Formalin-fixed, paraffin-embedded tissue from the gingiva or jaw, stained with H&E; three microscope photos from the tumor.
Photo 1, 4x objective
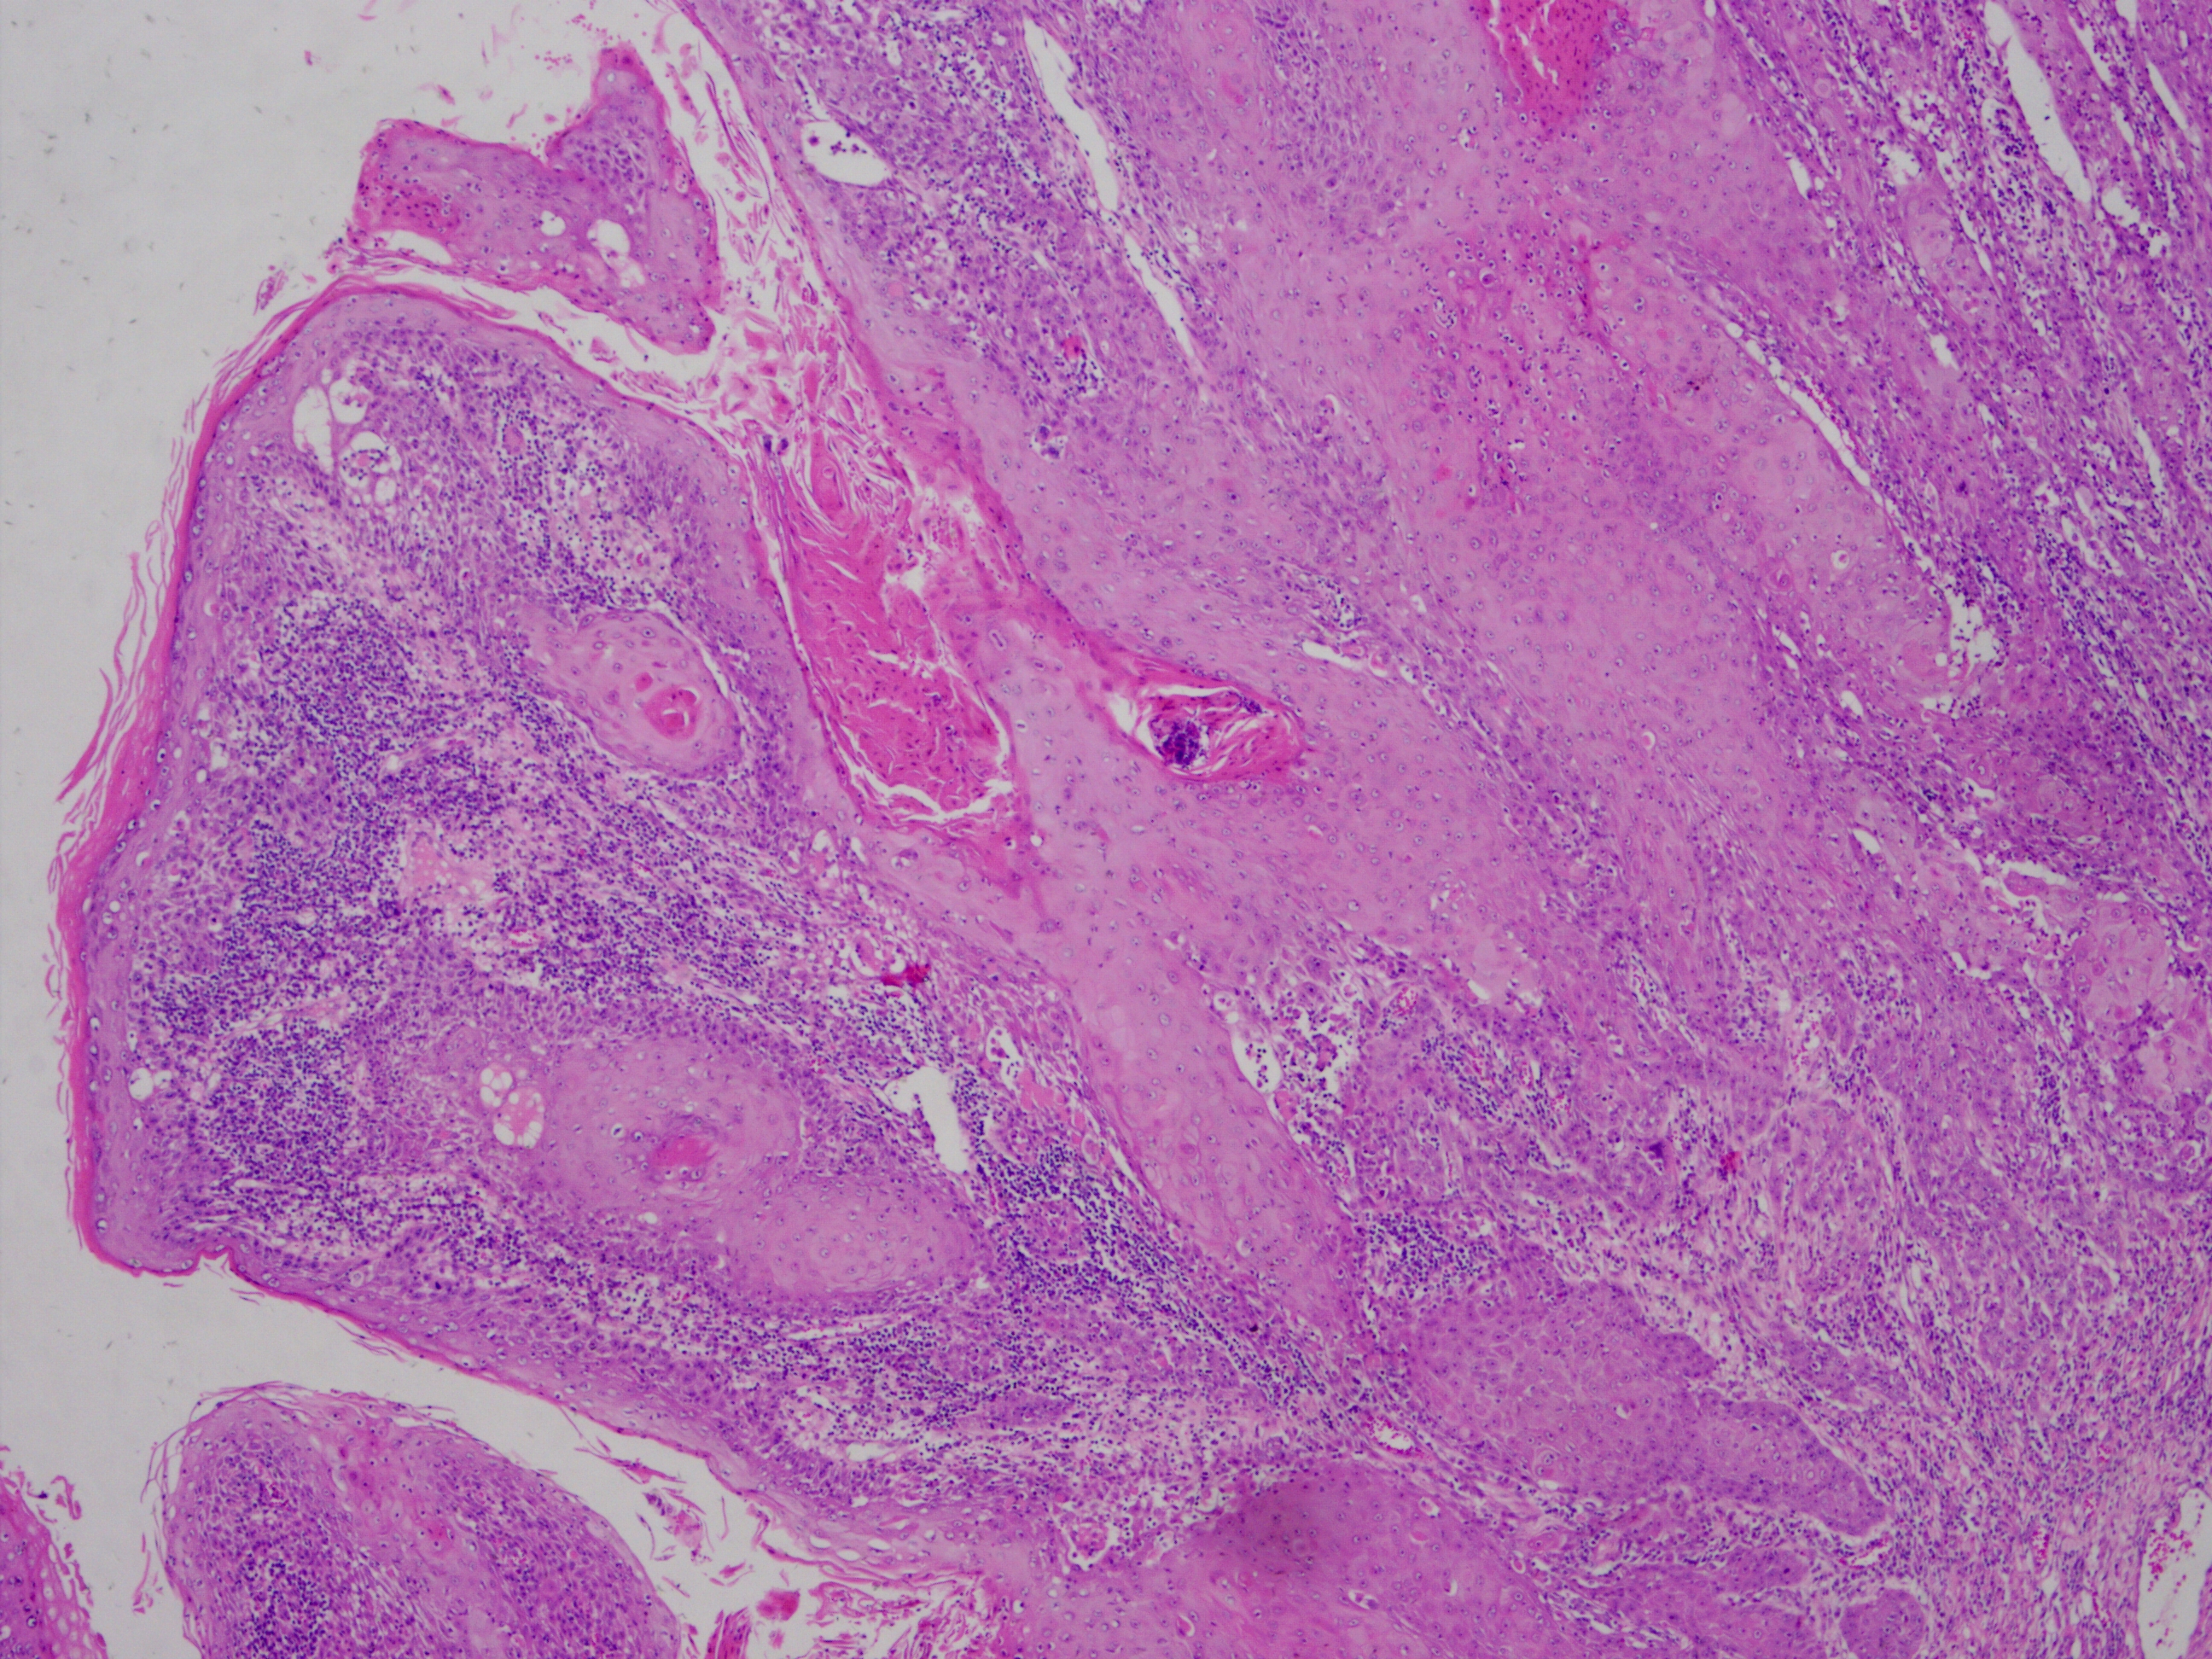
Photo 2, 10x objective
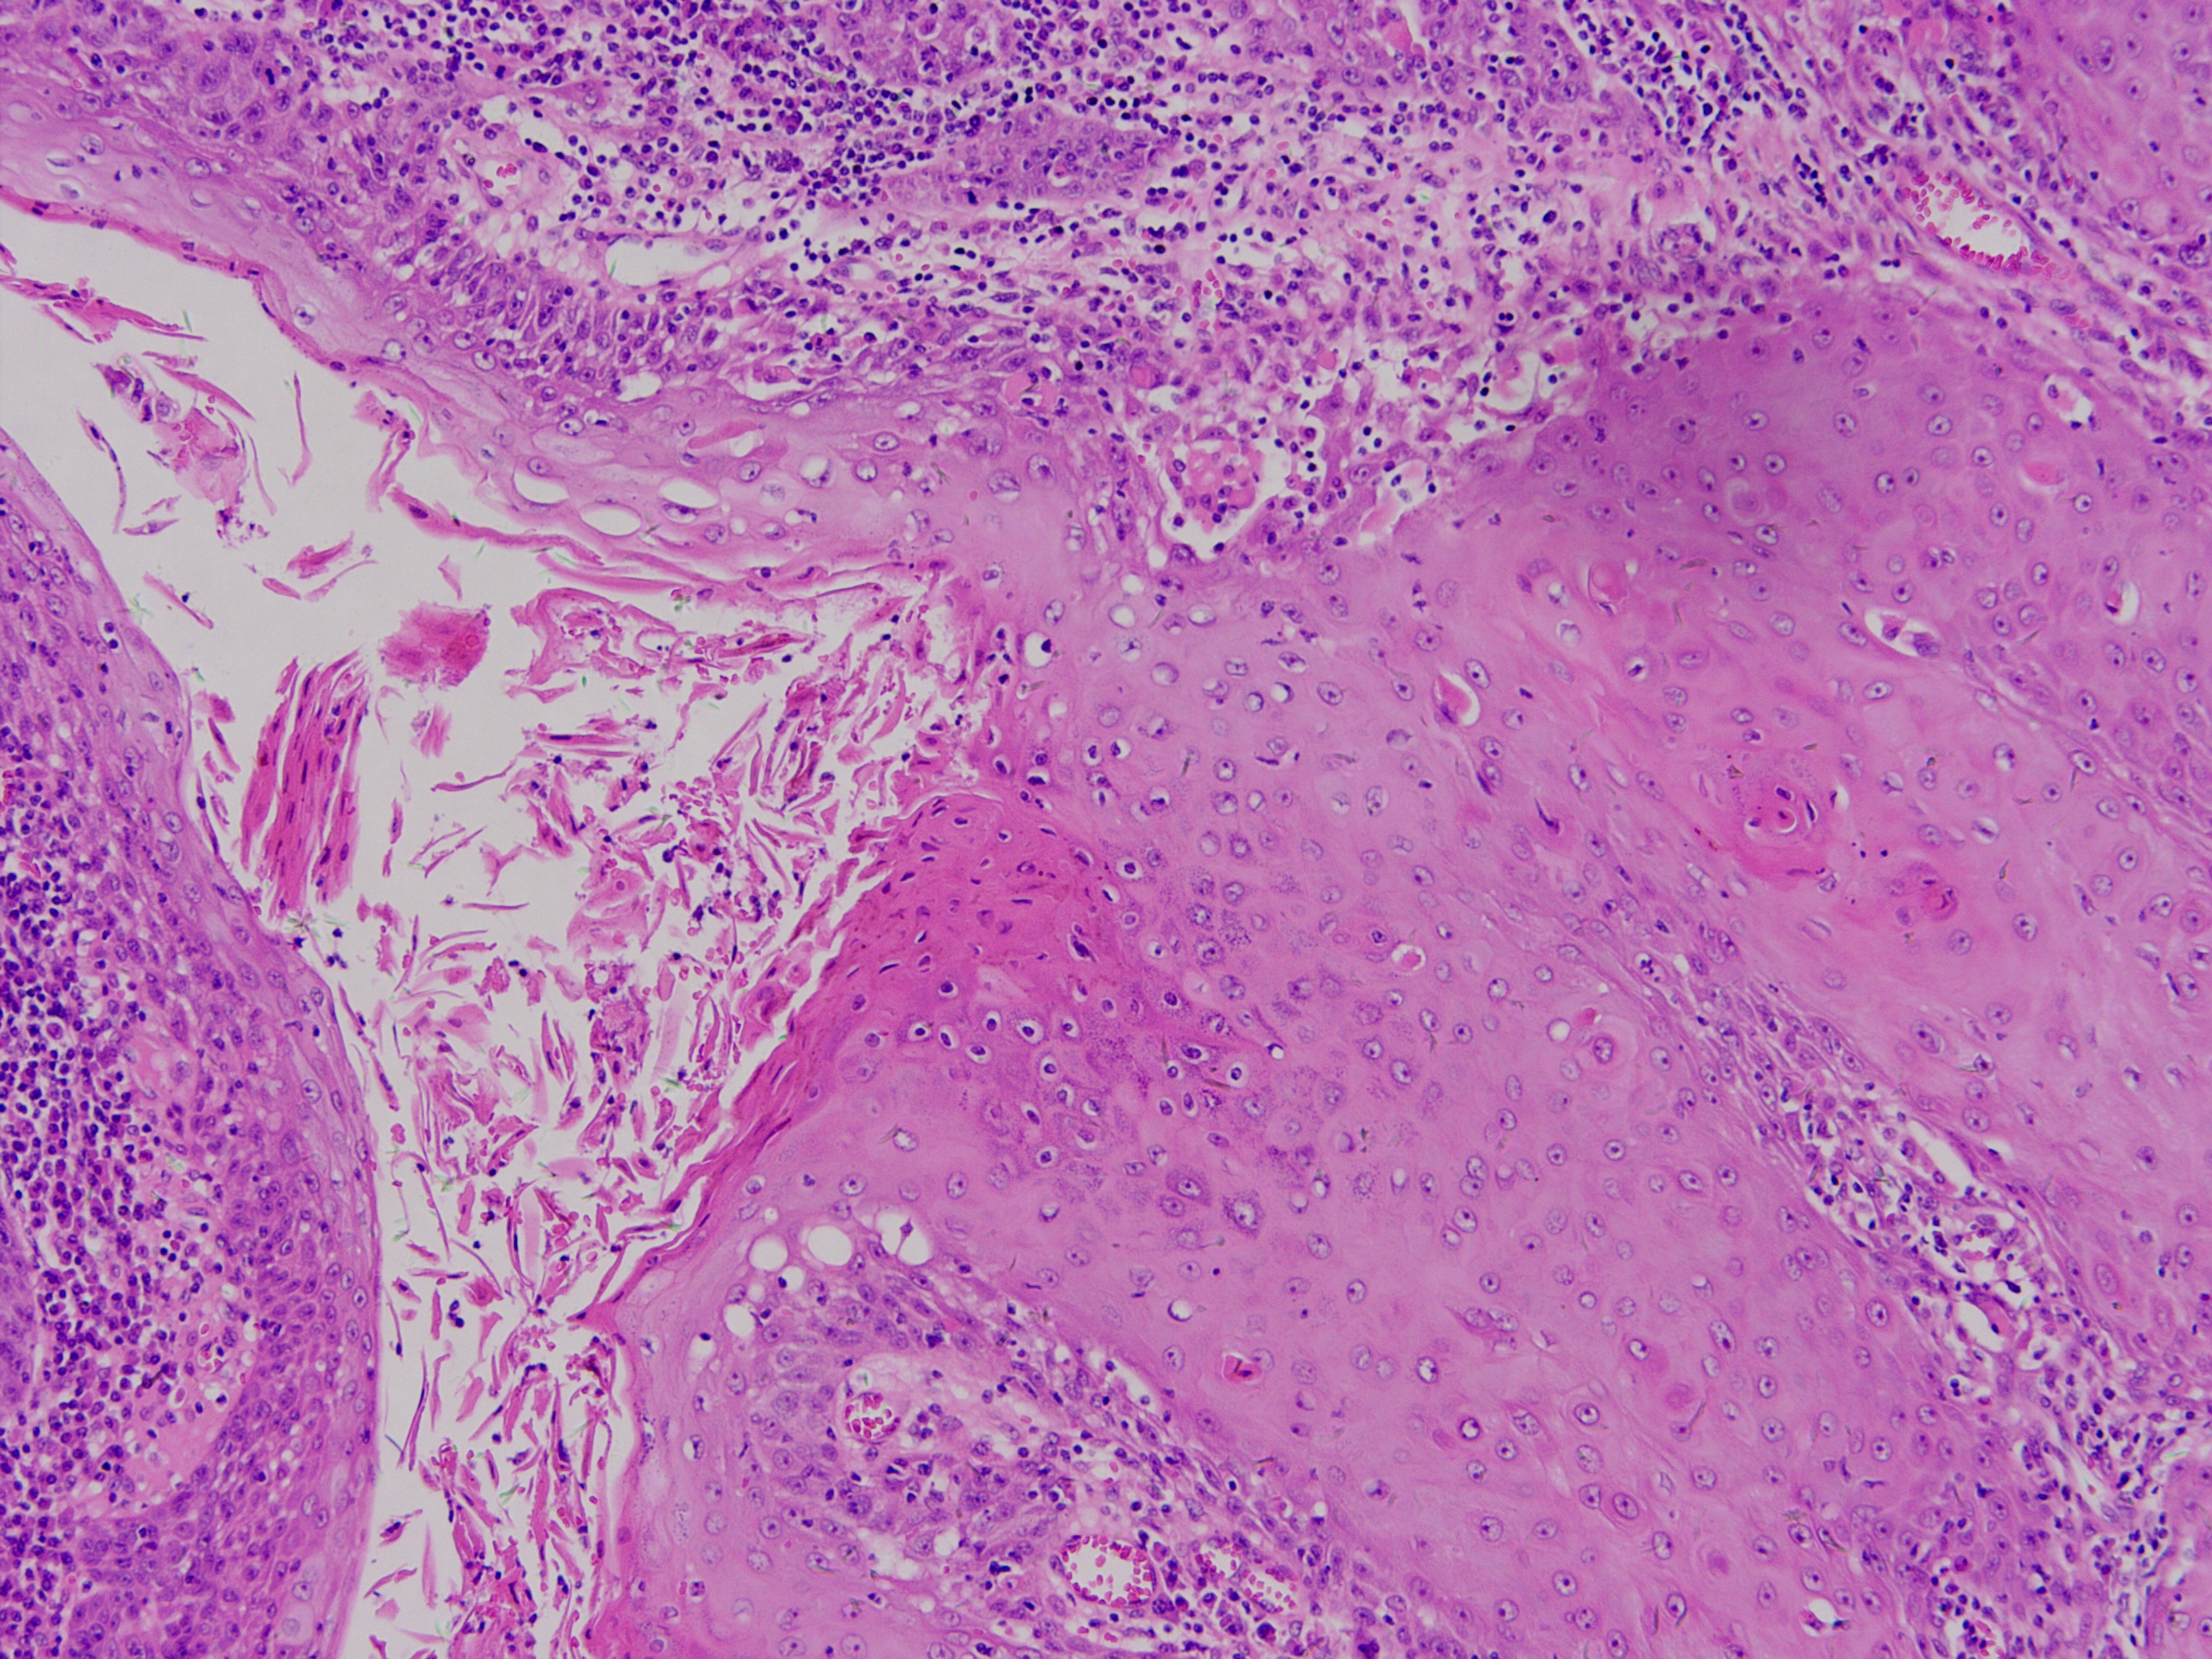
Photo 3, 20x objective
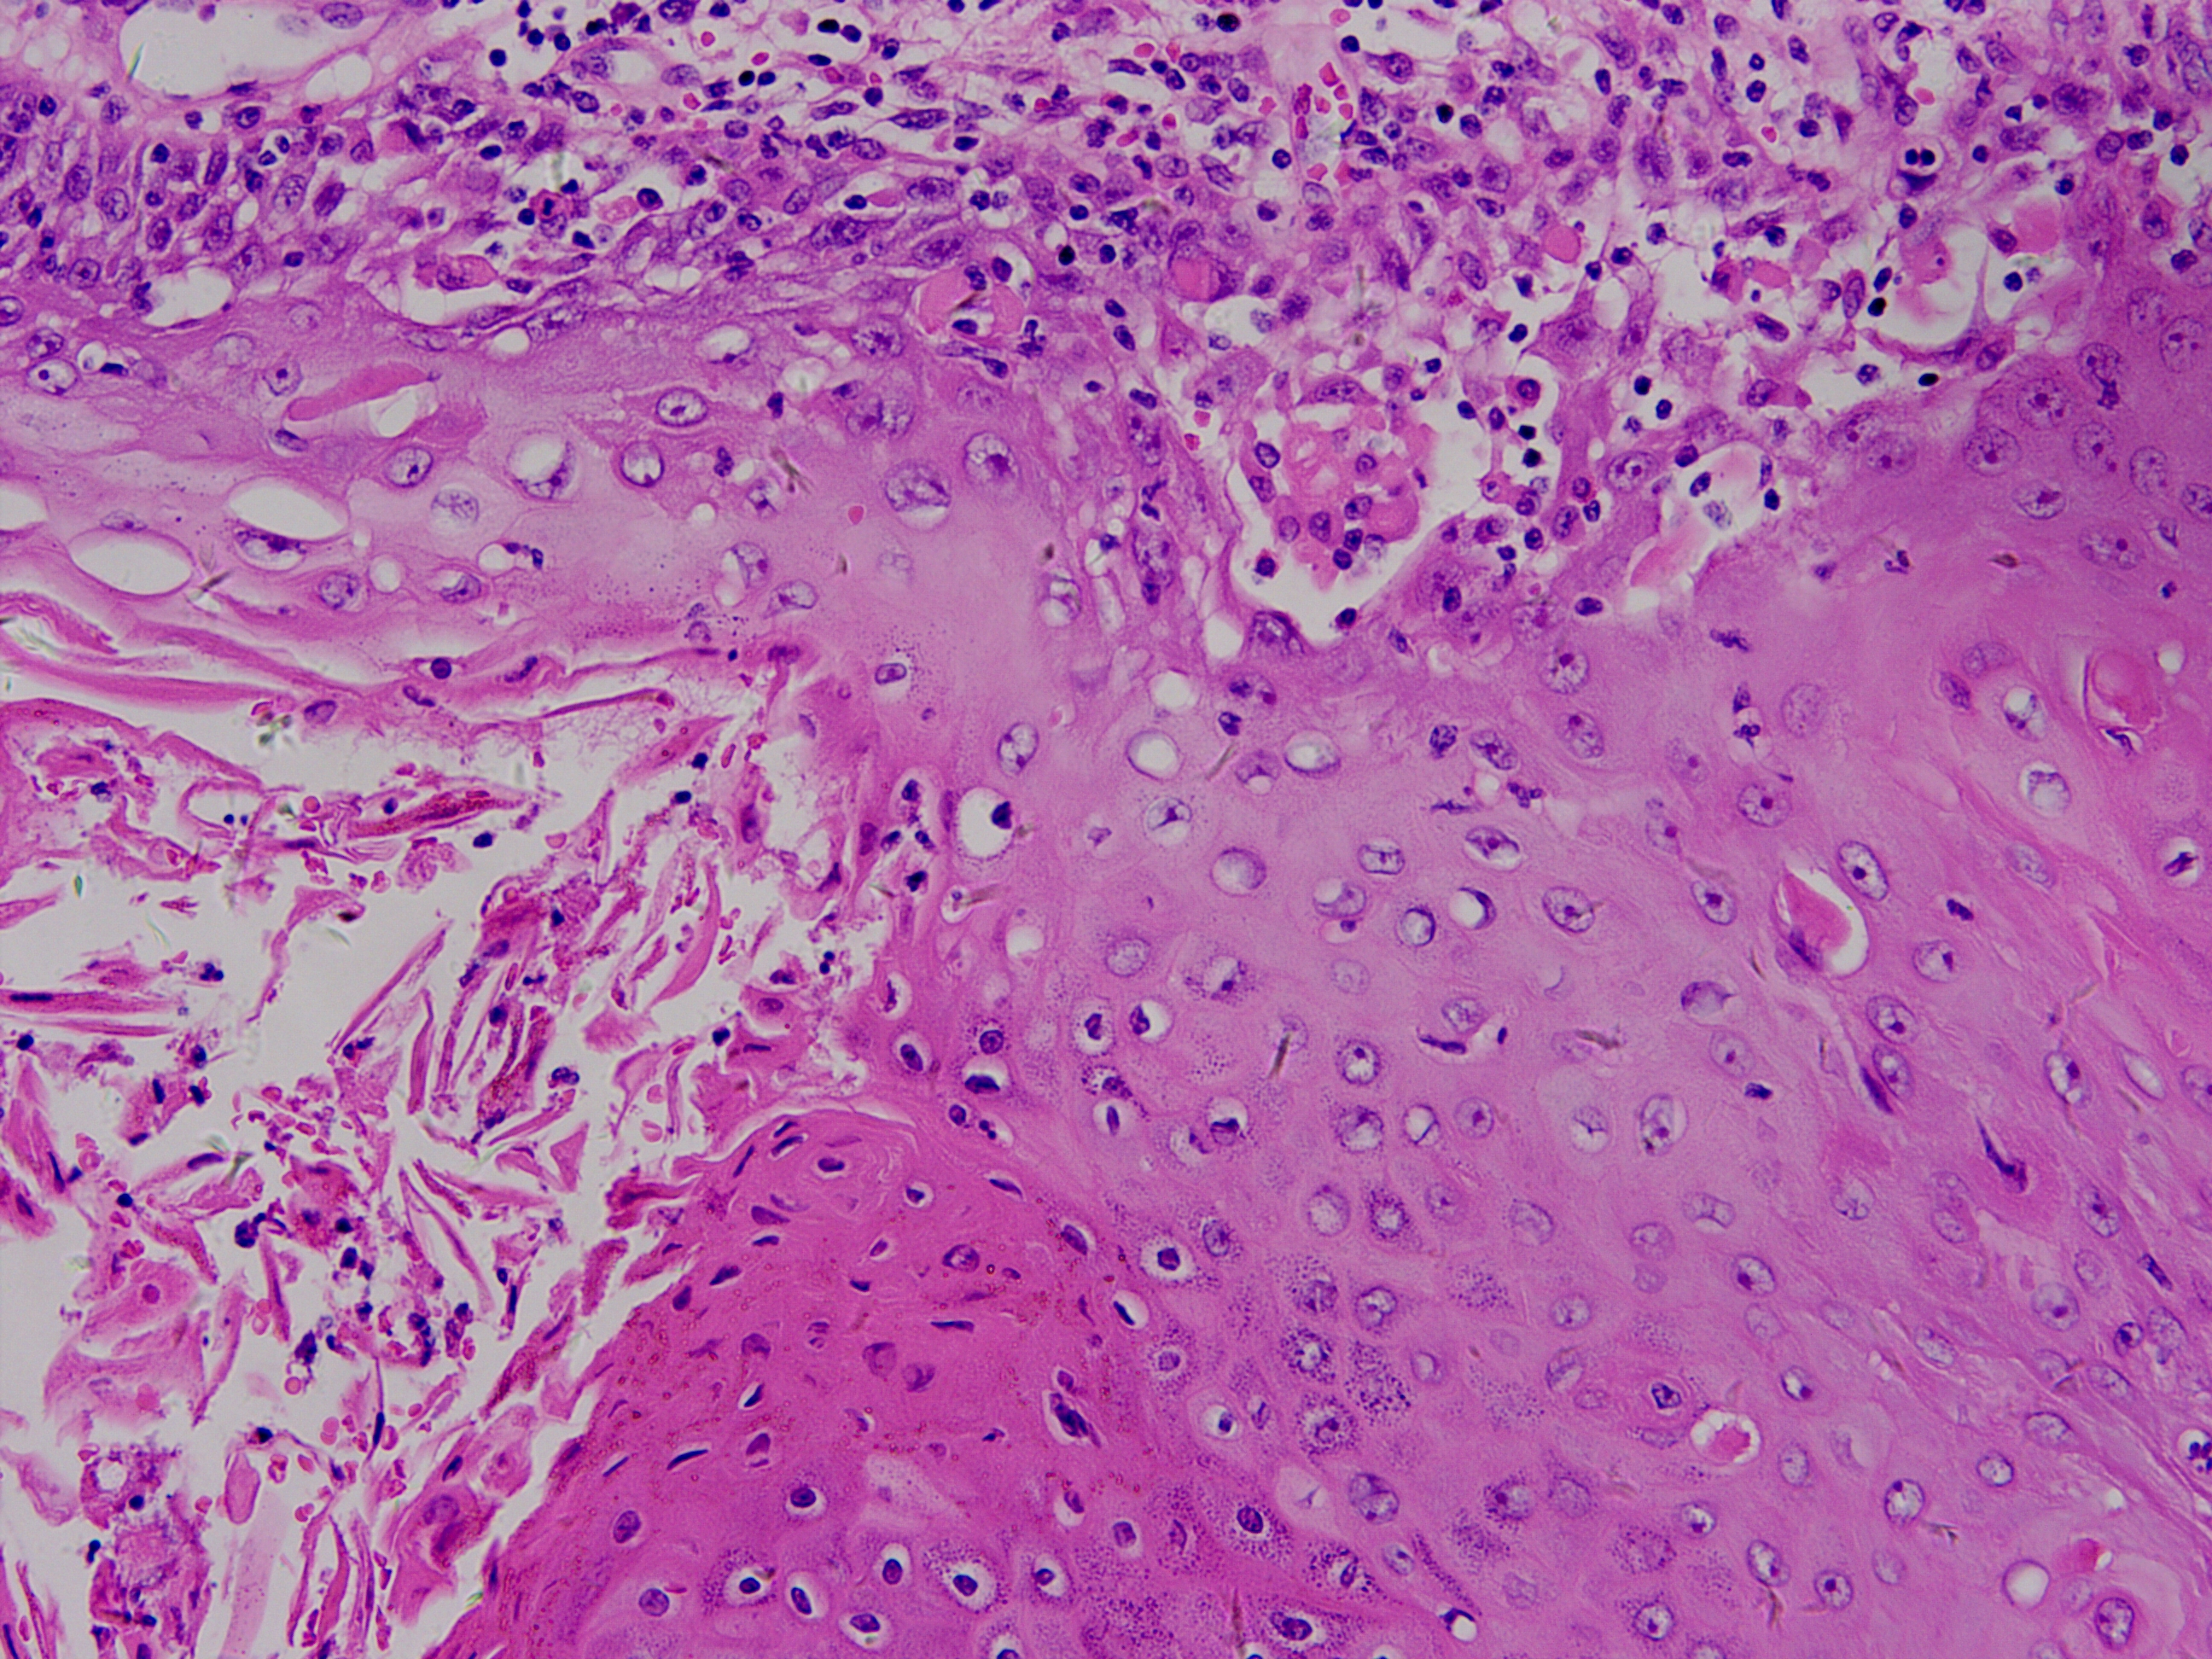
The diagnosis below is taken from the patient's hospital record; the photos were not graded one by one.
Pathology gave a diagnosis of squamous cell carcinoma, well differentiated.